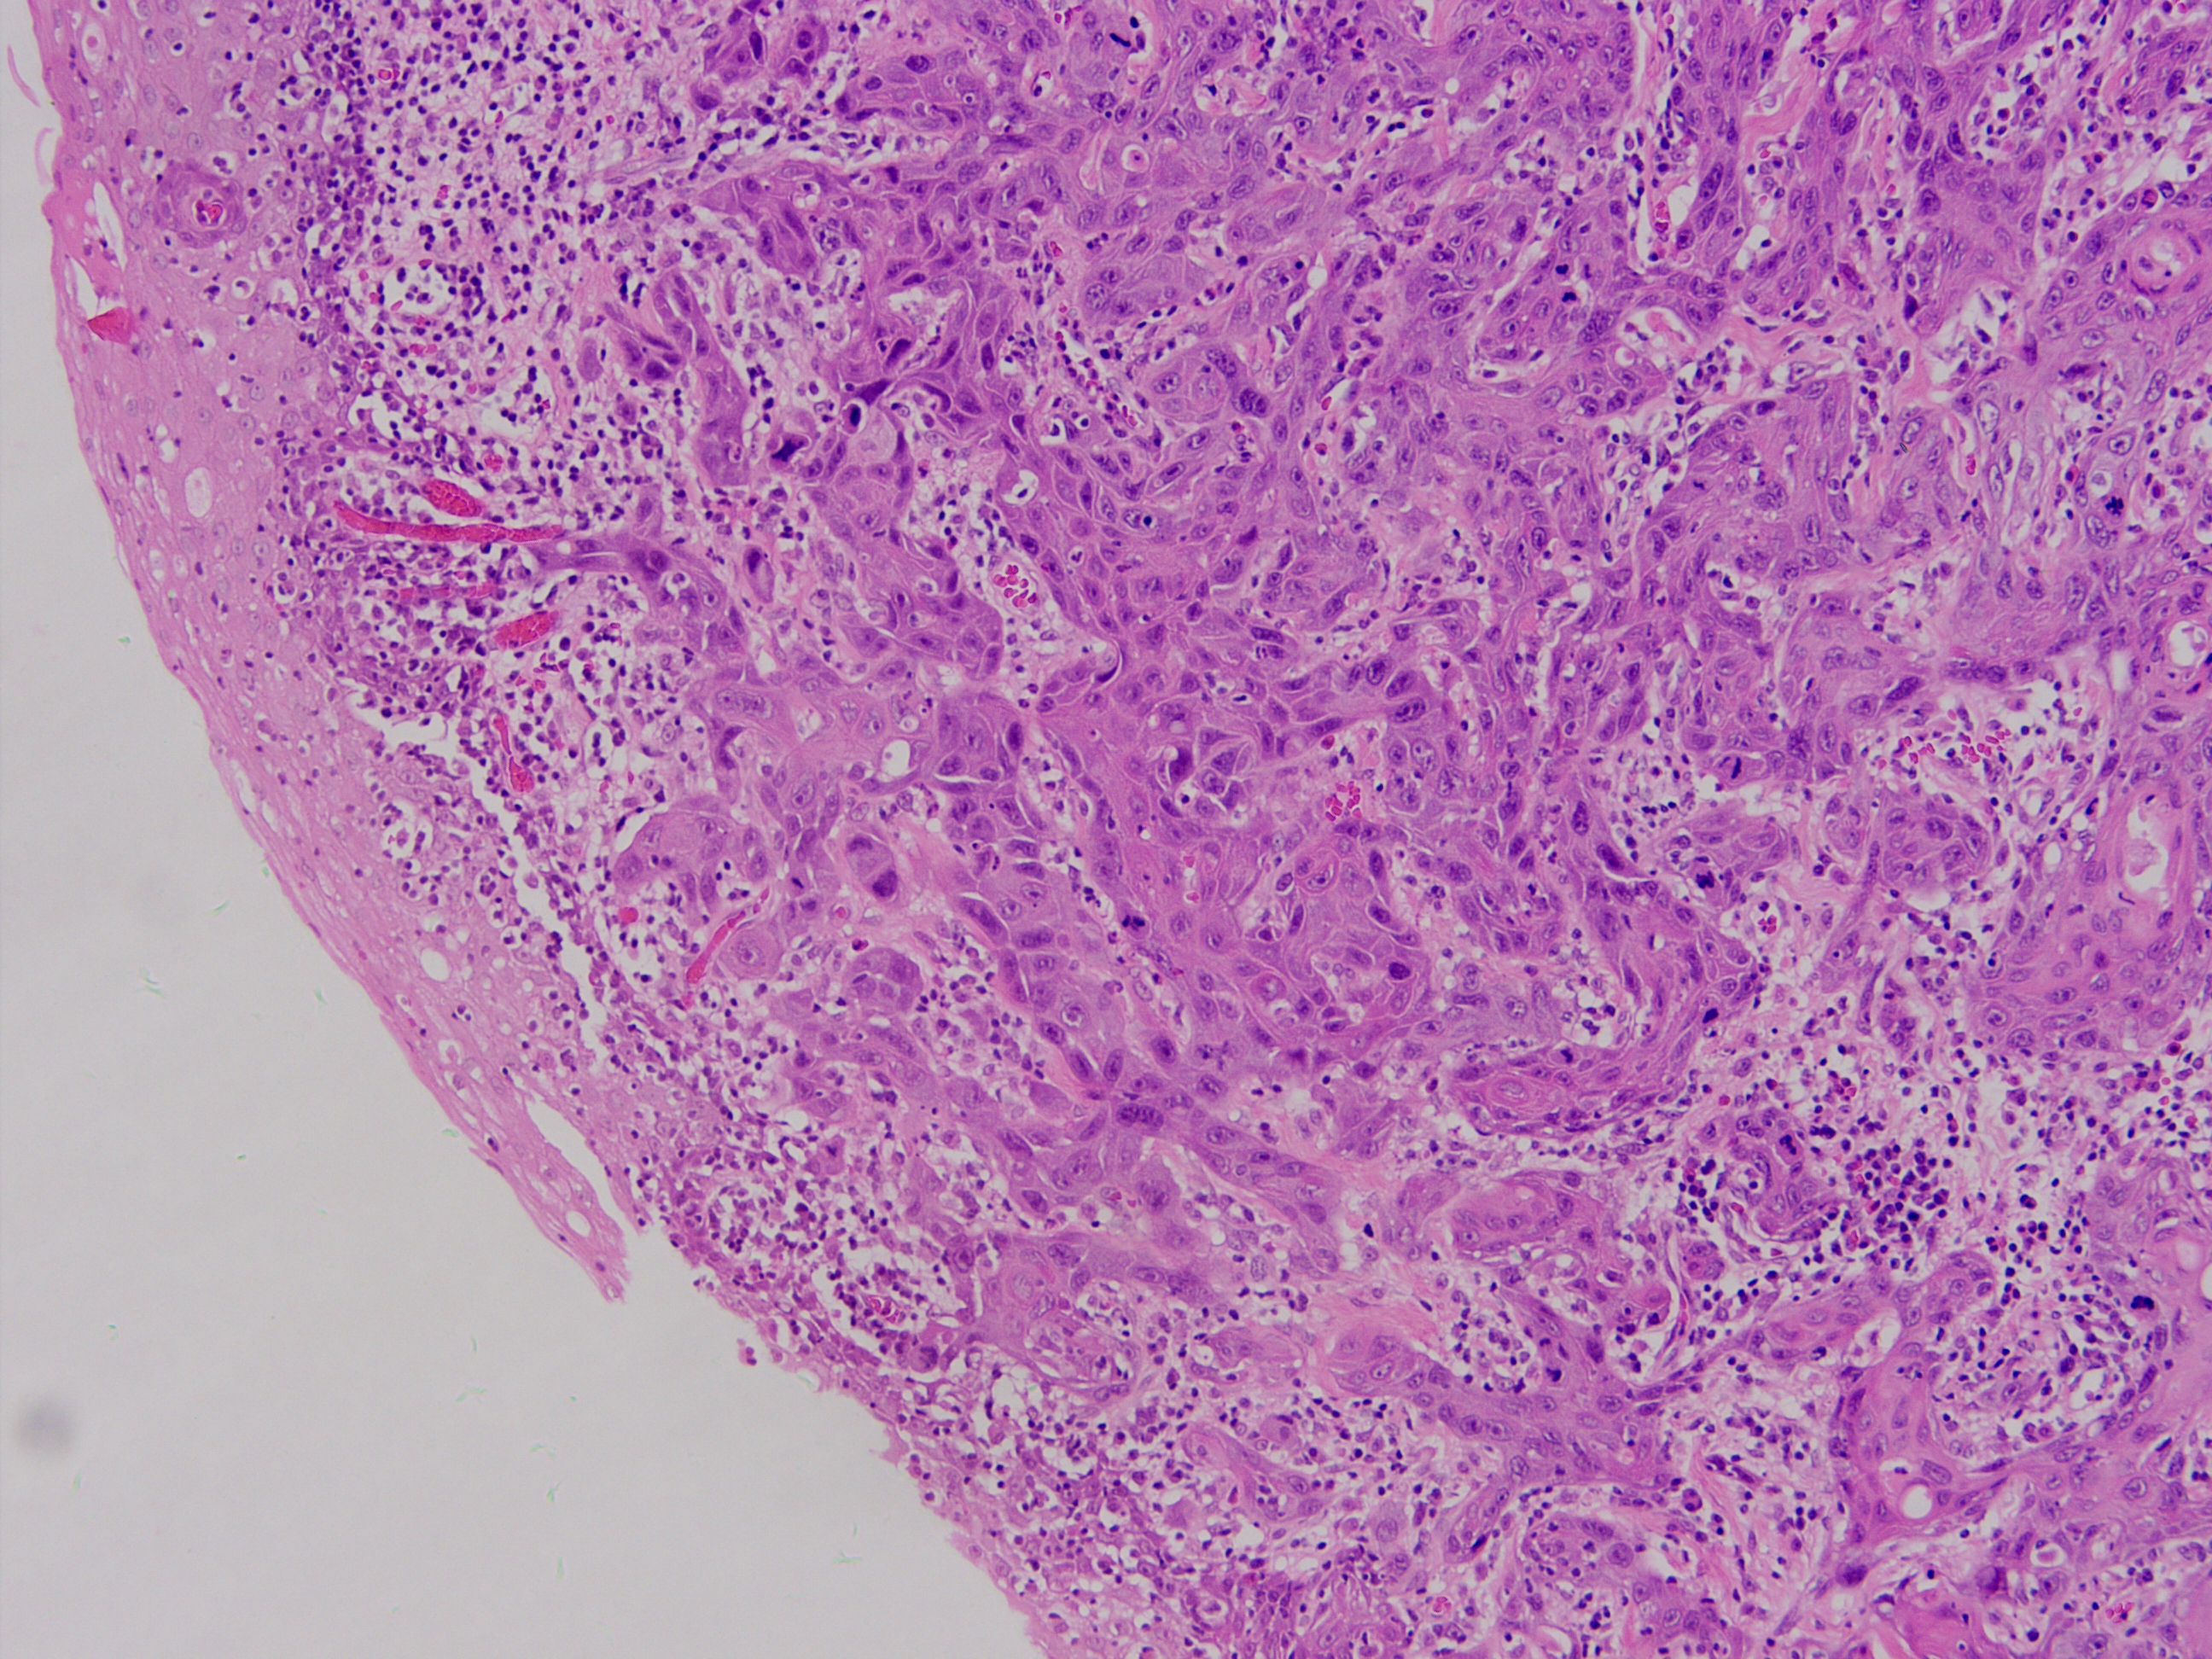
Image 1: H&E stain, 10x objective.
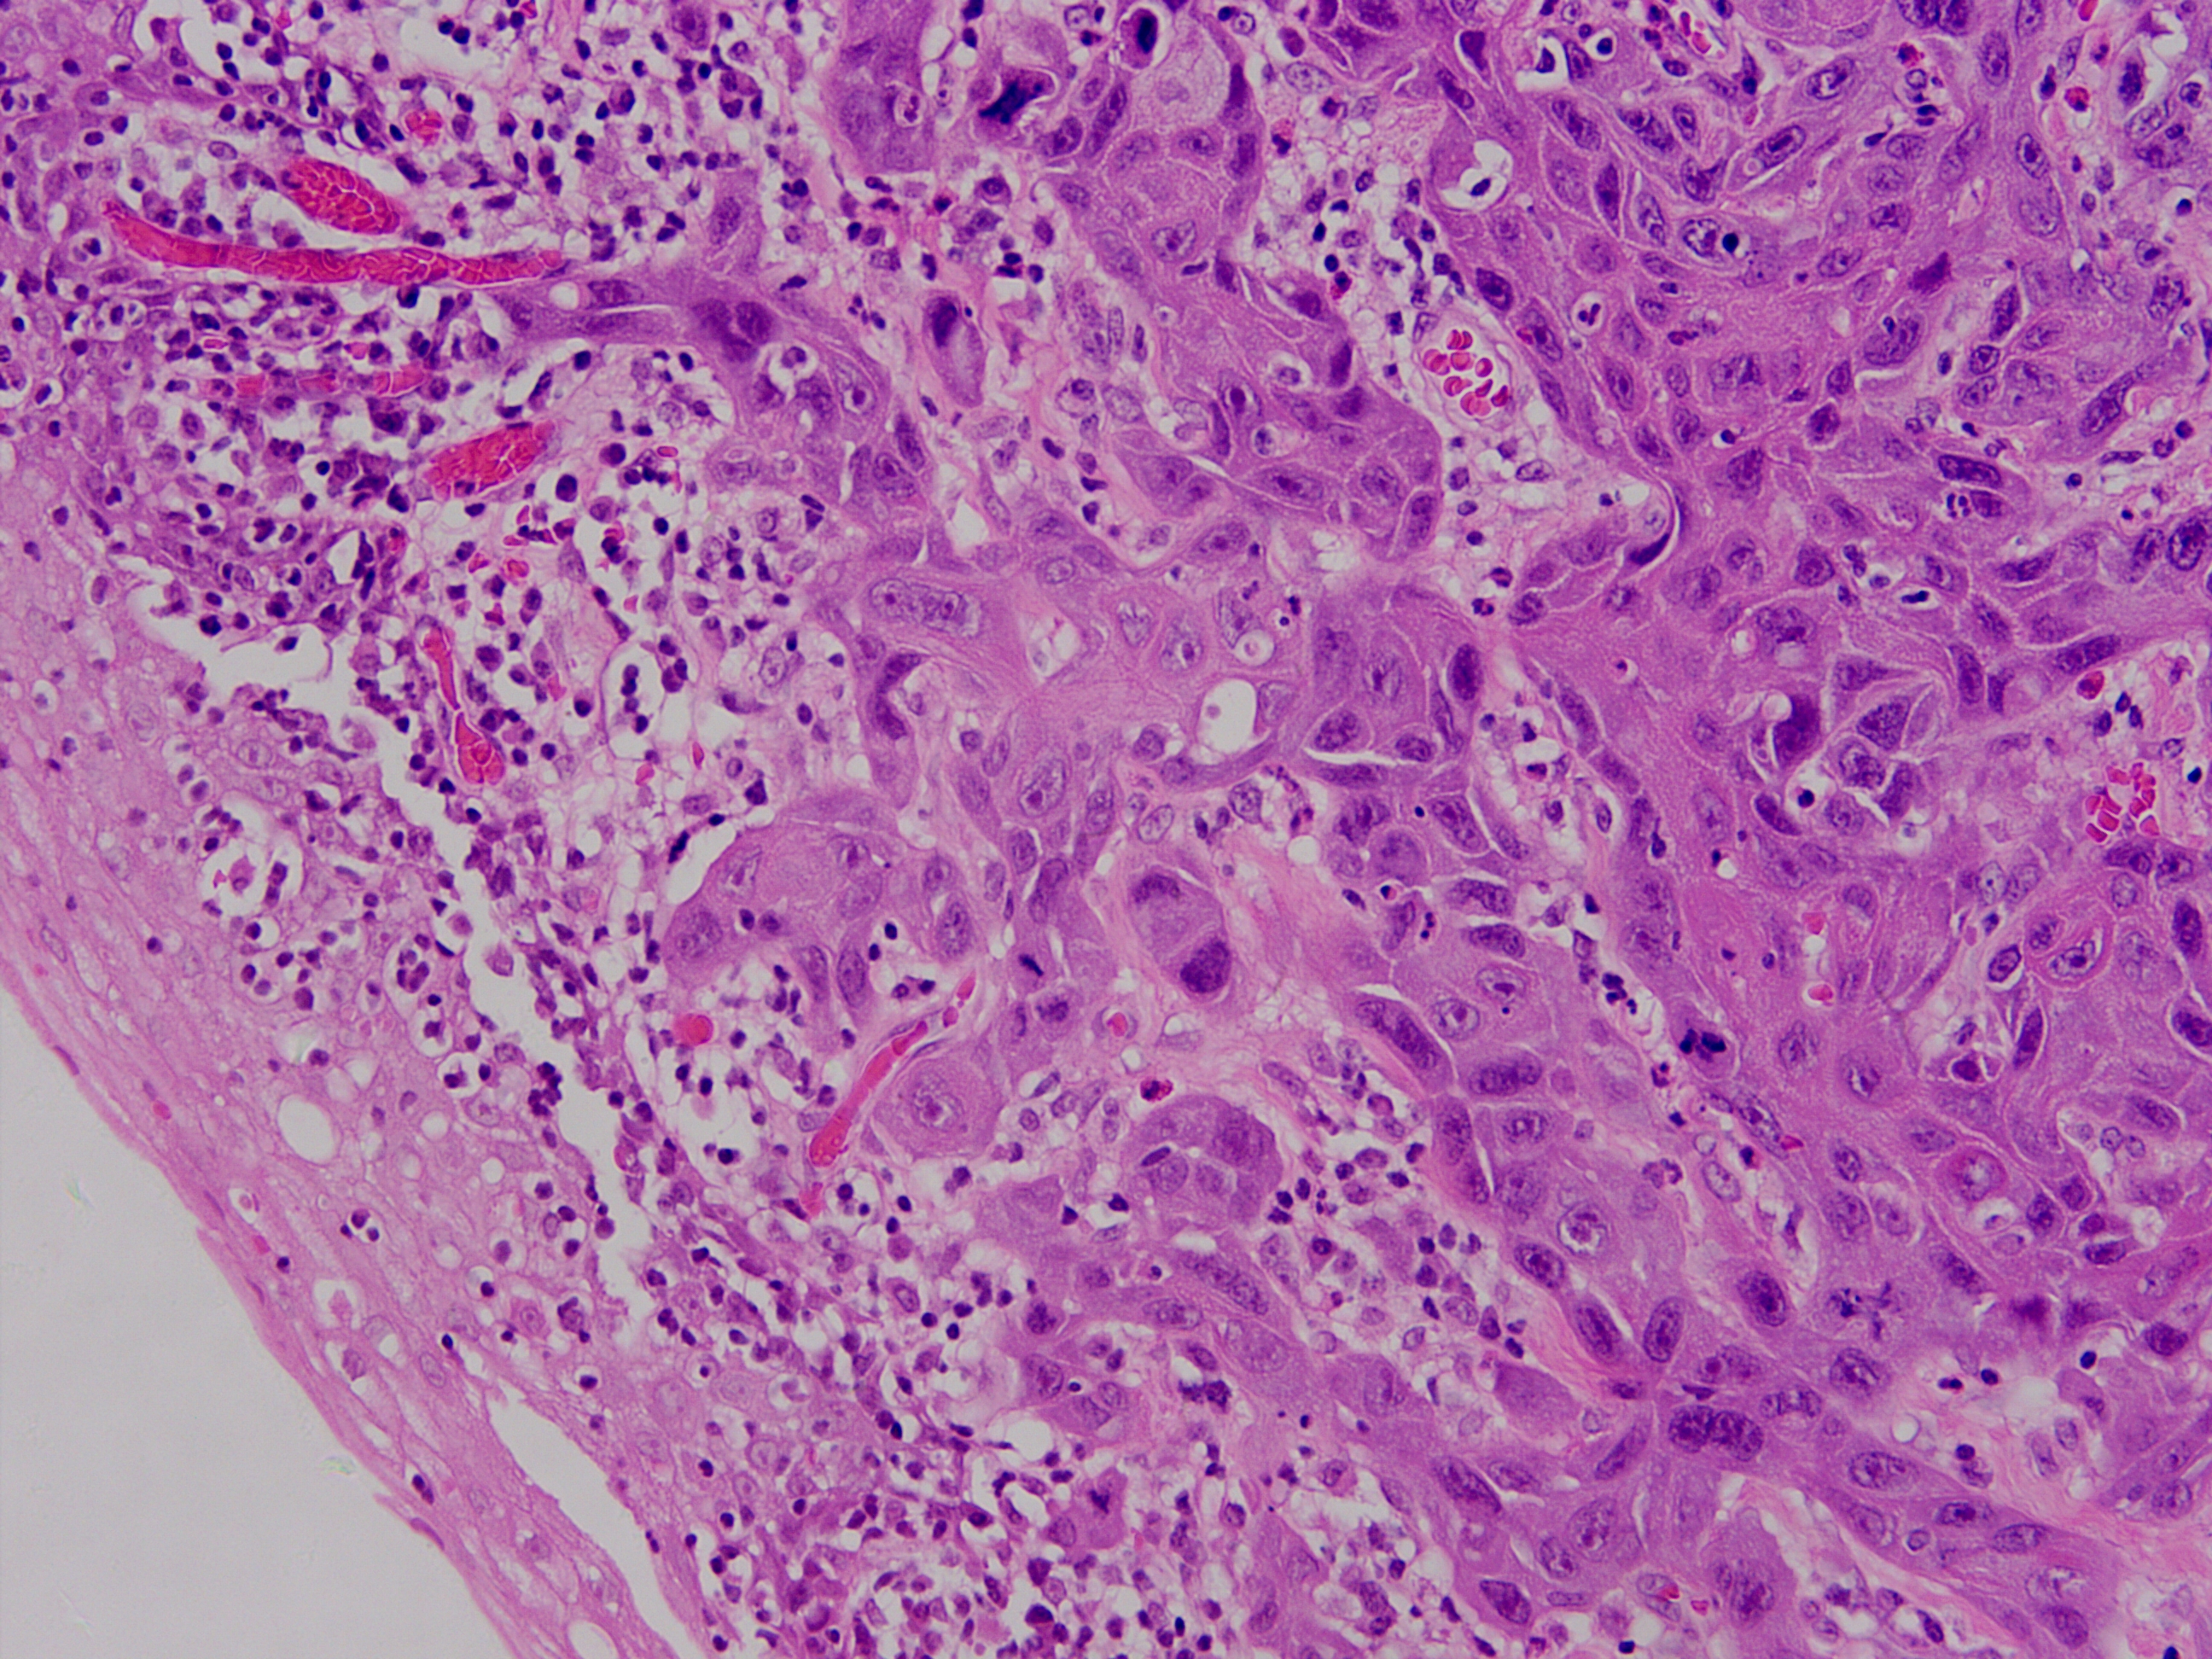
Image 2: H&E stain, 20x objective.
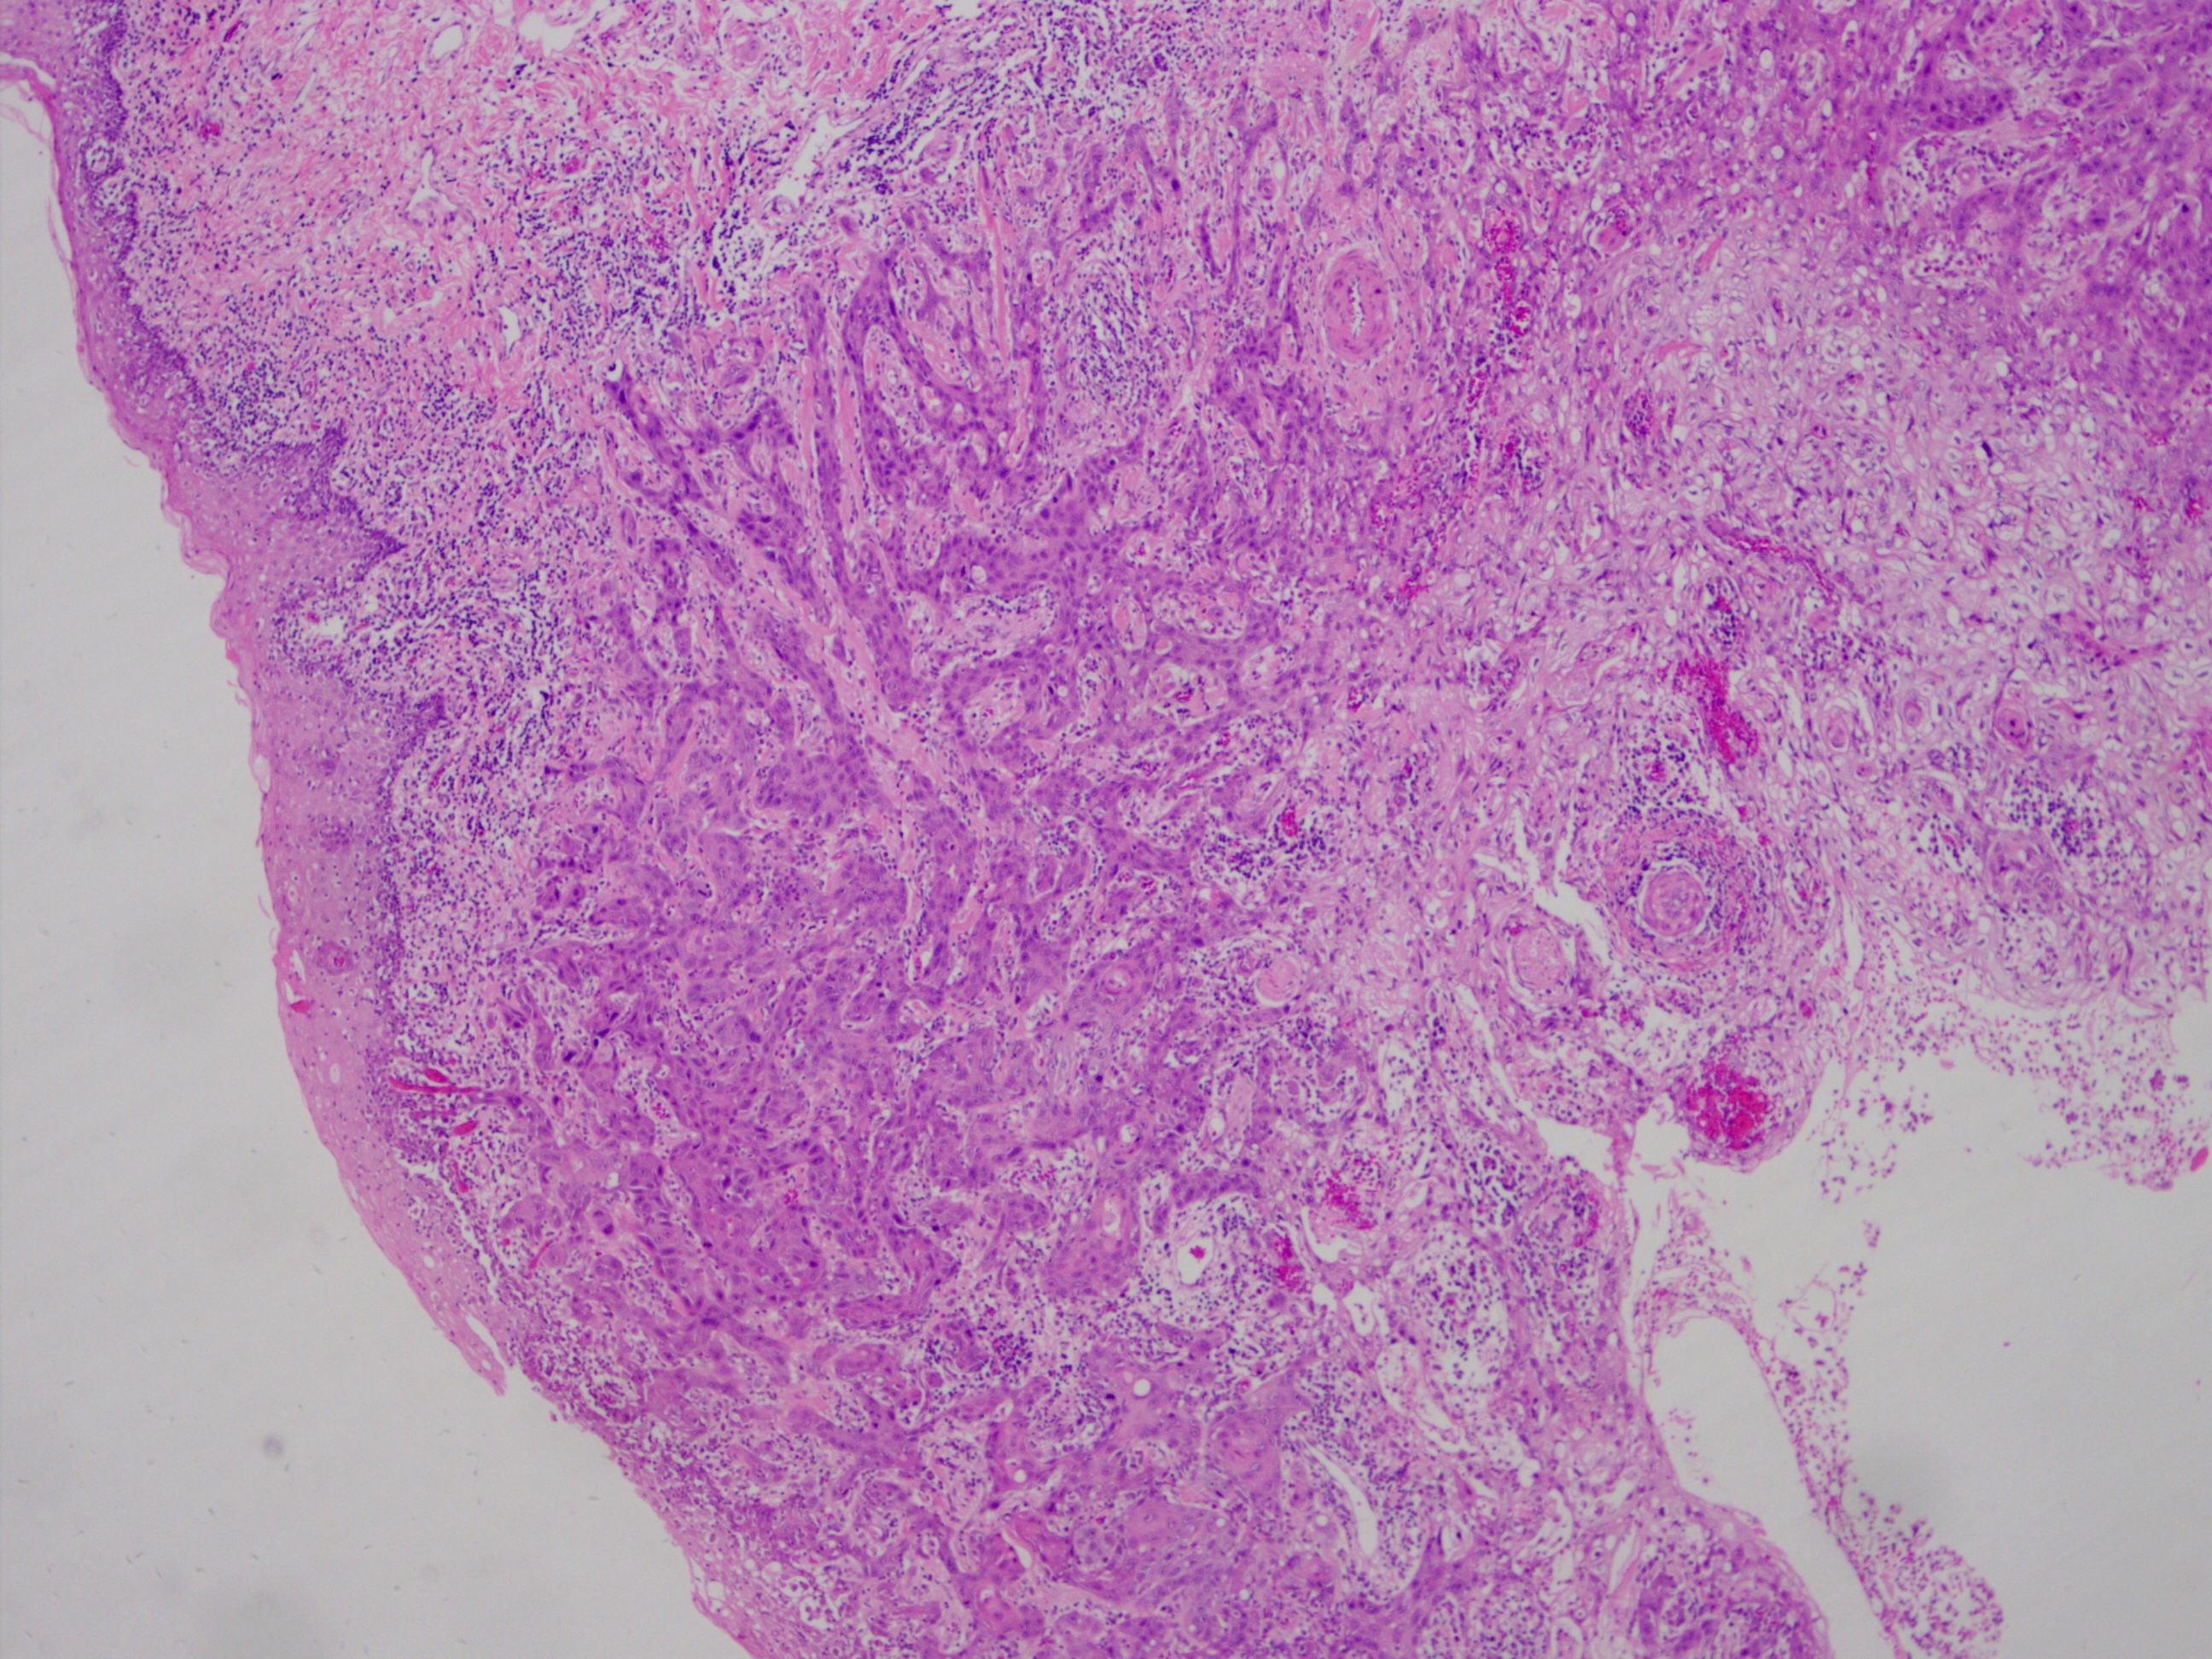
Image 3: H&E stain, 4x objective.
Light microscopy, hematoxylin and eosin stain, tissue from the gingiva or jaw. In view is the lesion.
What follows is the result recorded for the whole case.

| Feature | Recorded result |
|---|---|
| Diagnosis | squamous cell carcinoma |
| Differentiation | moderately differentiated |